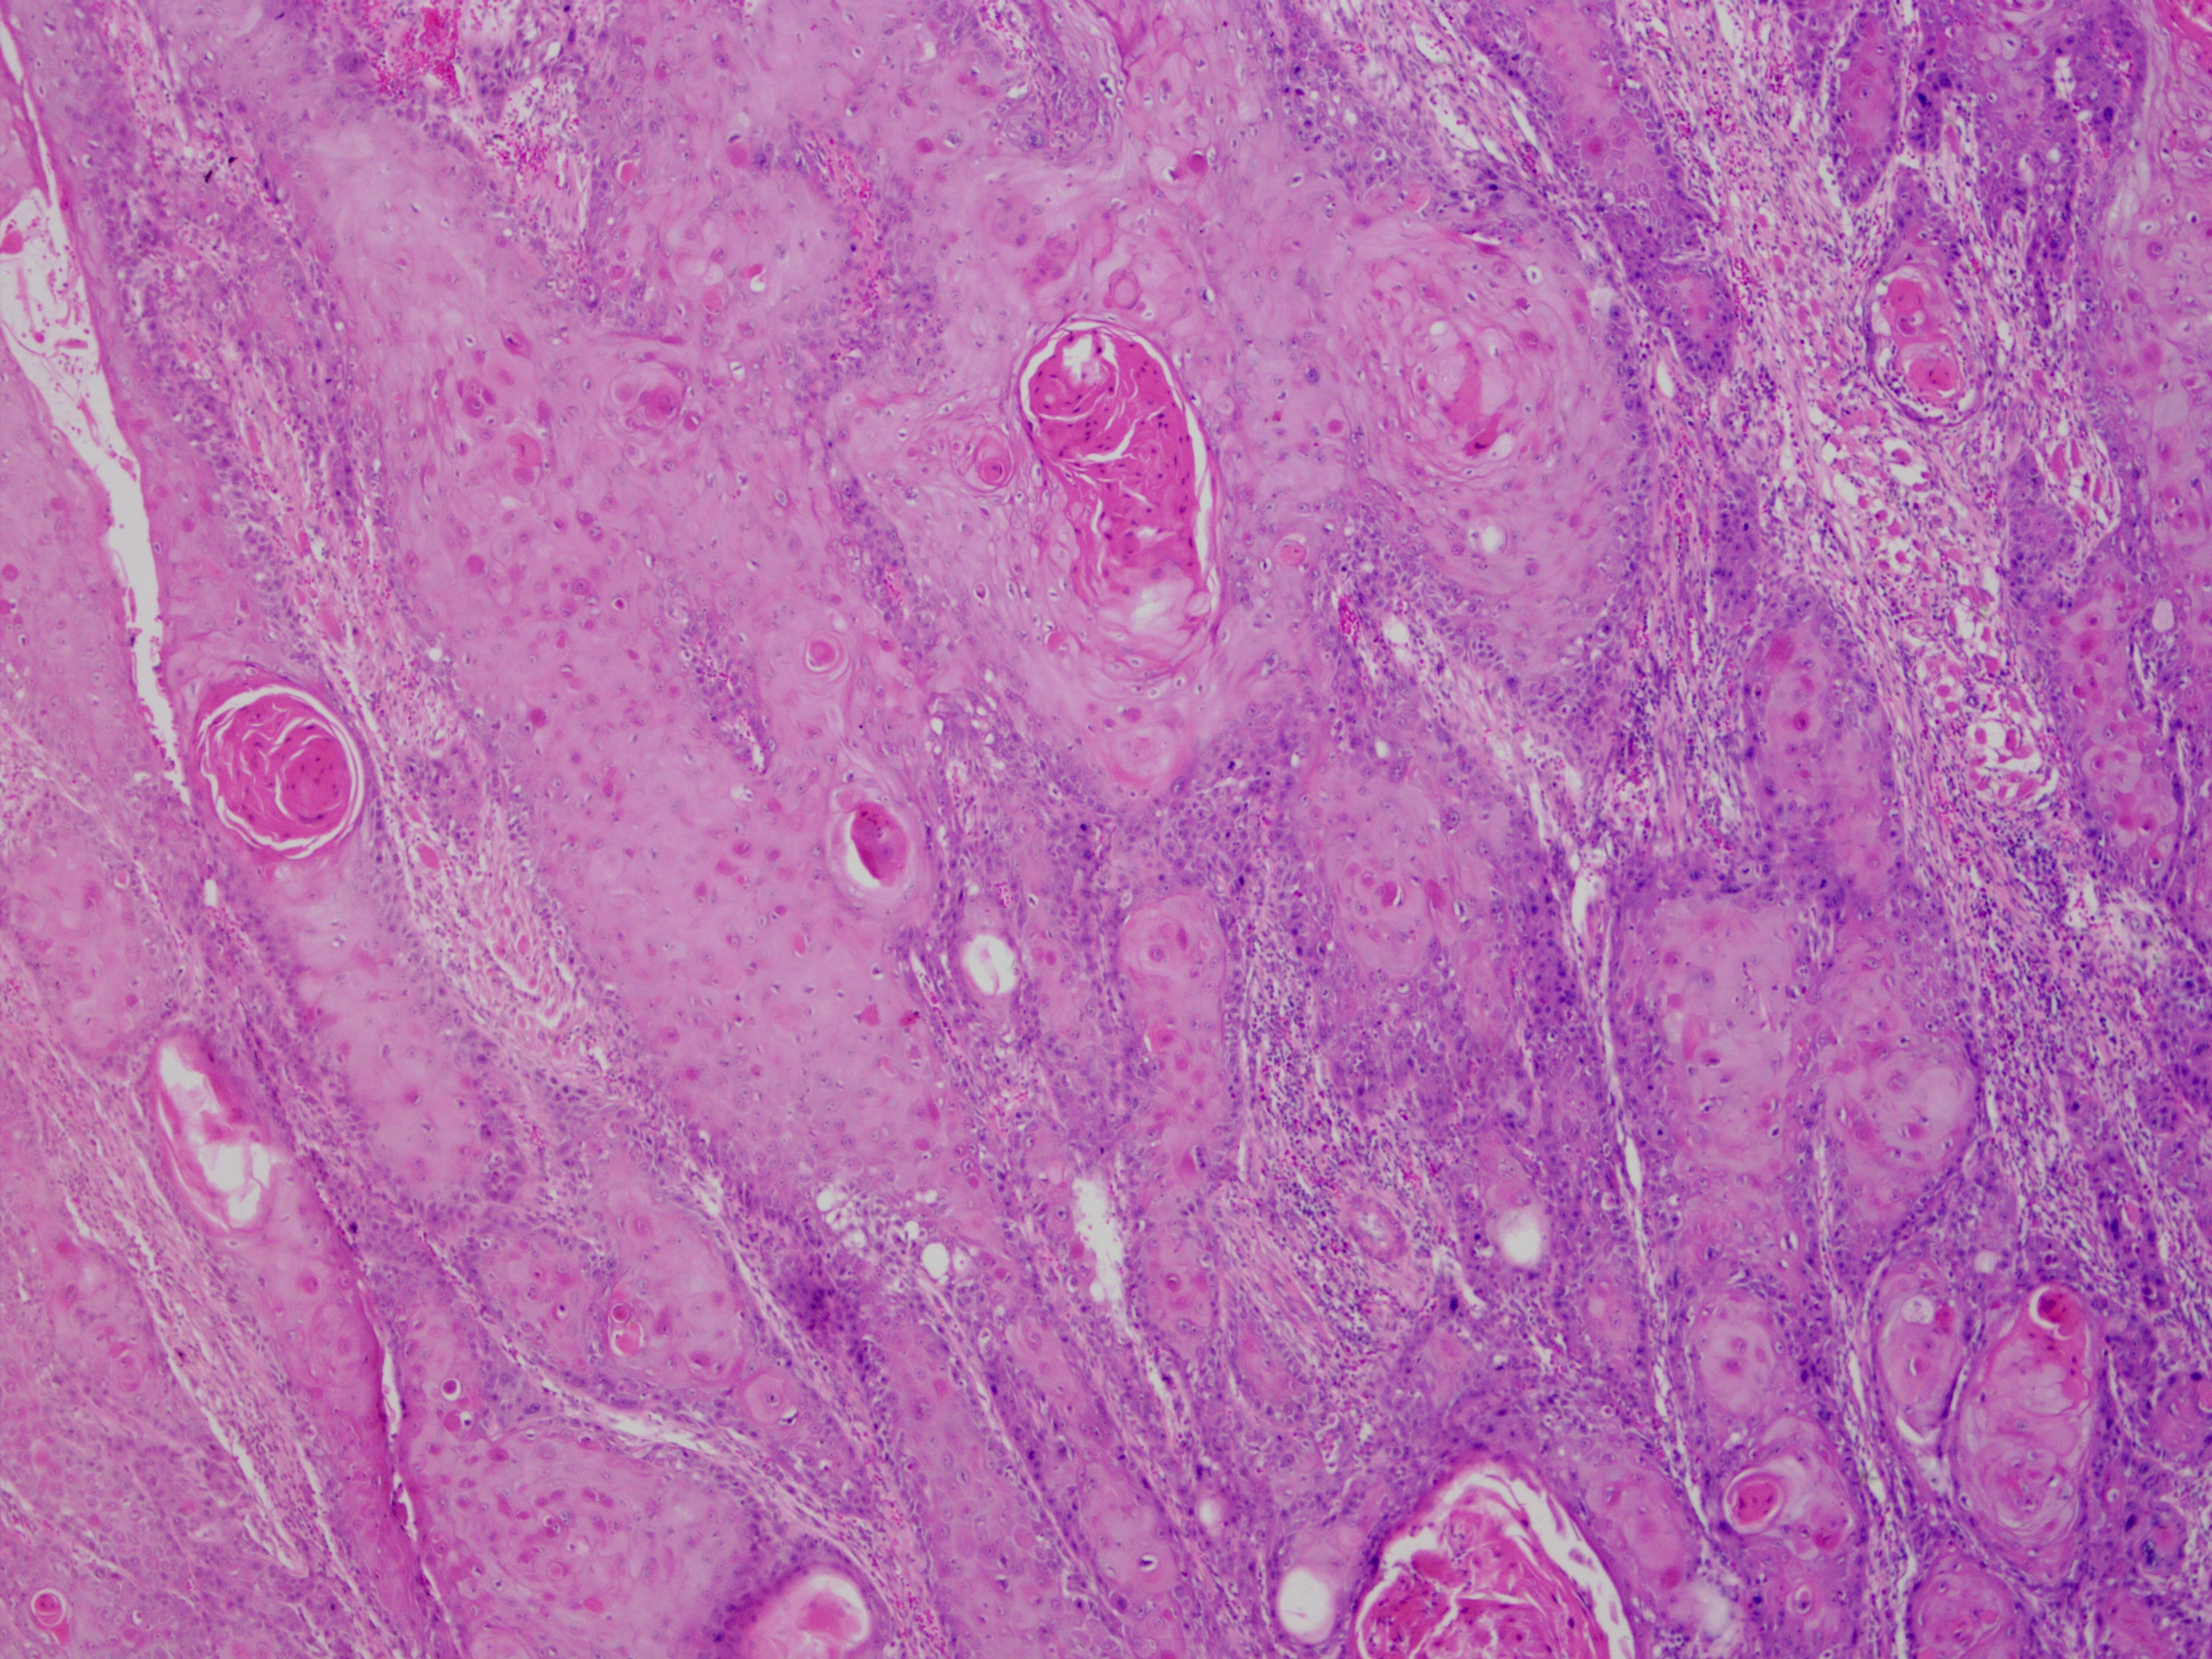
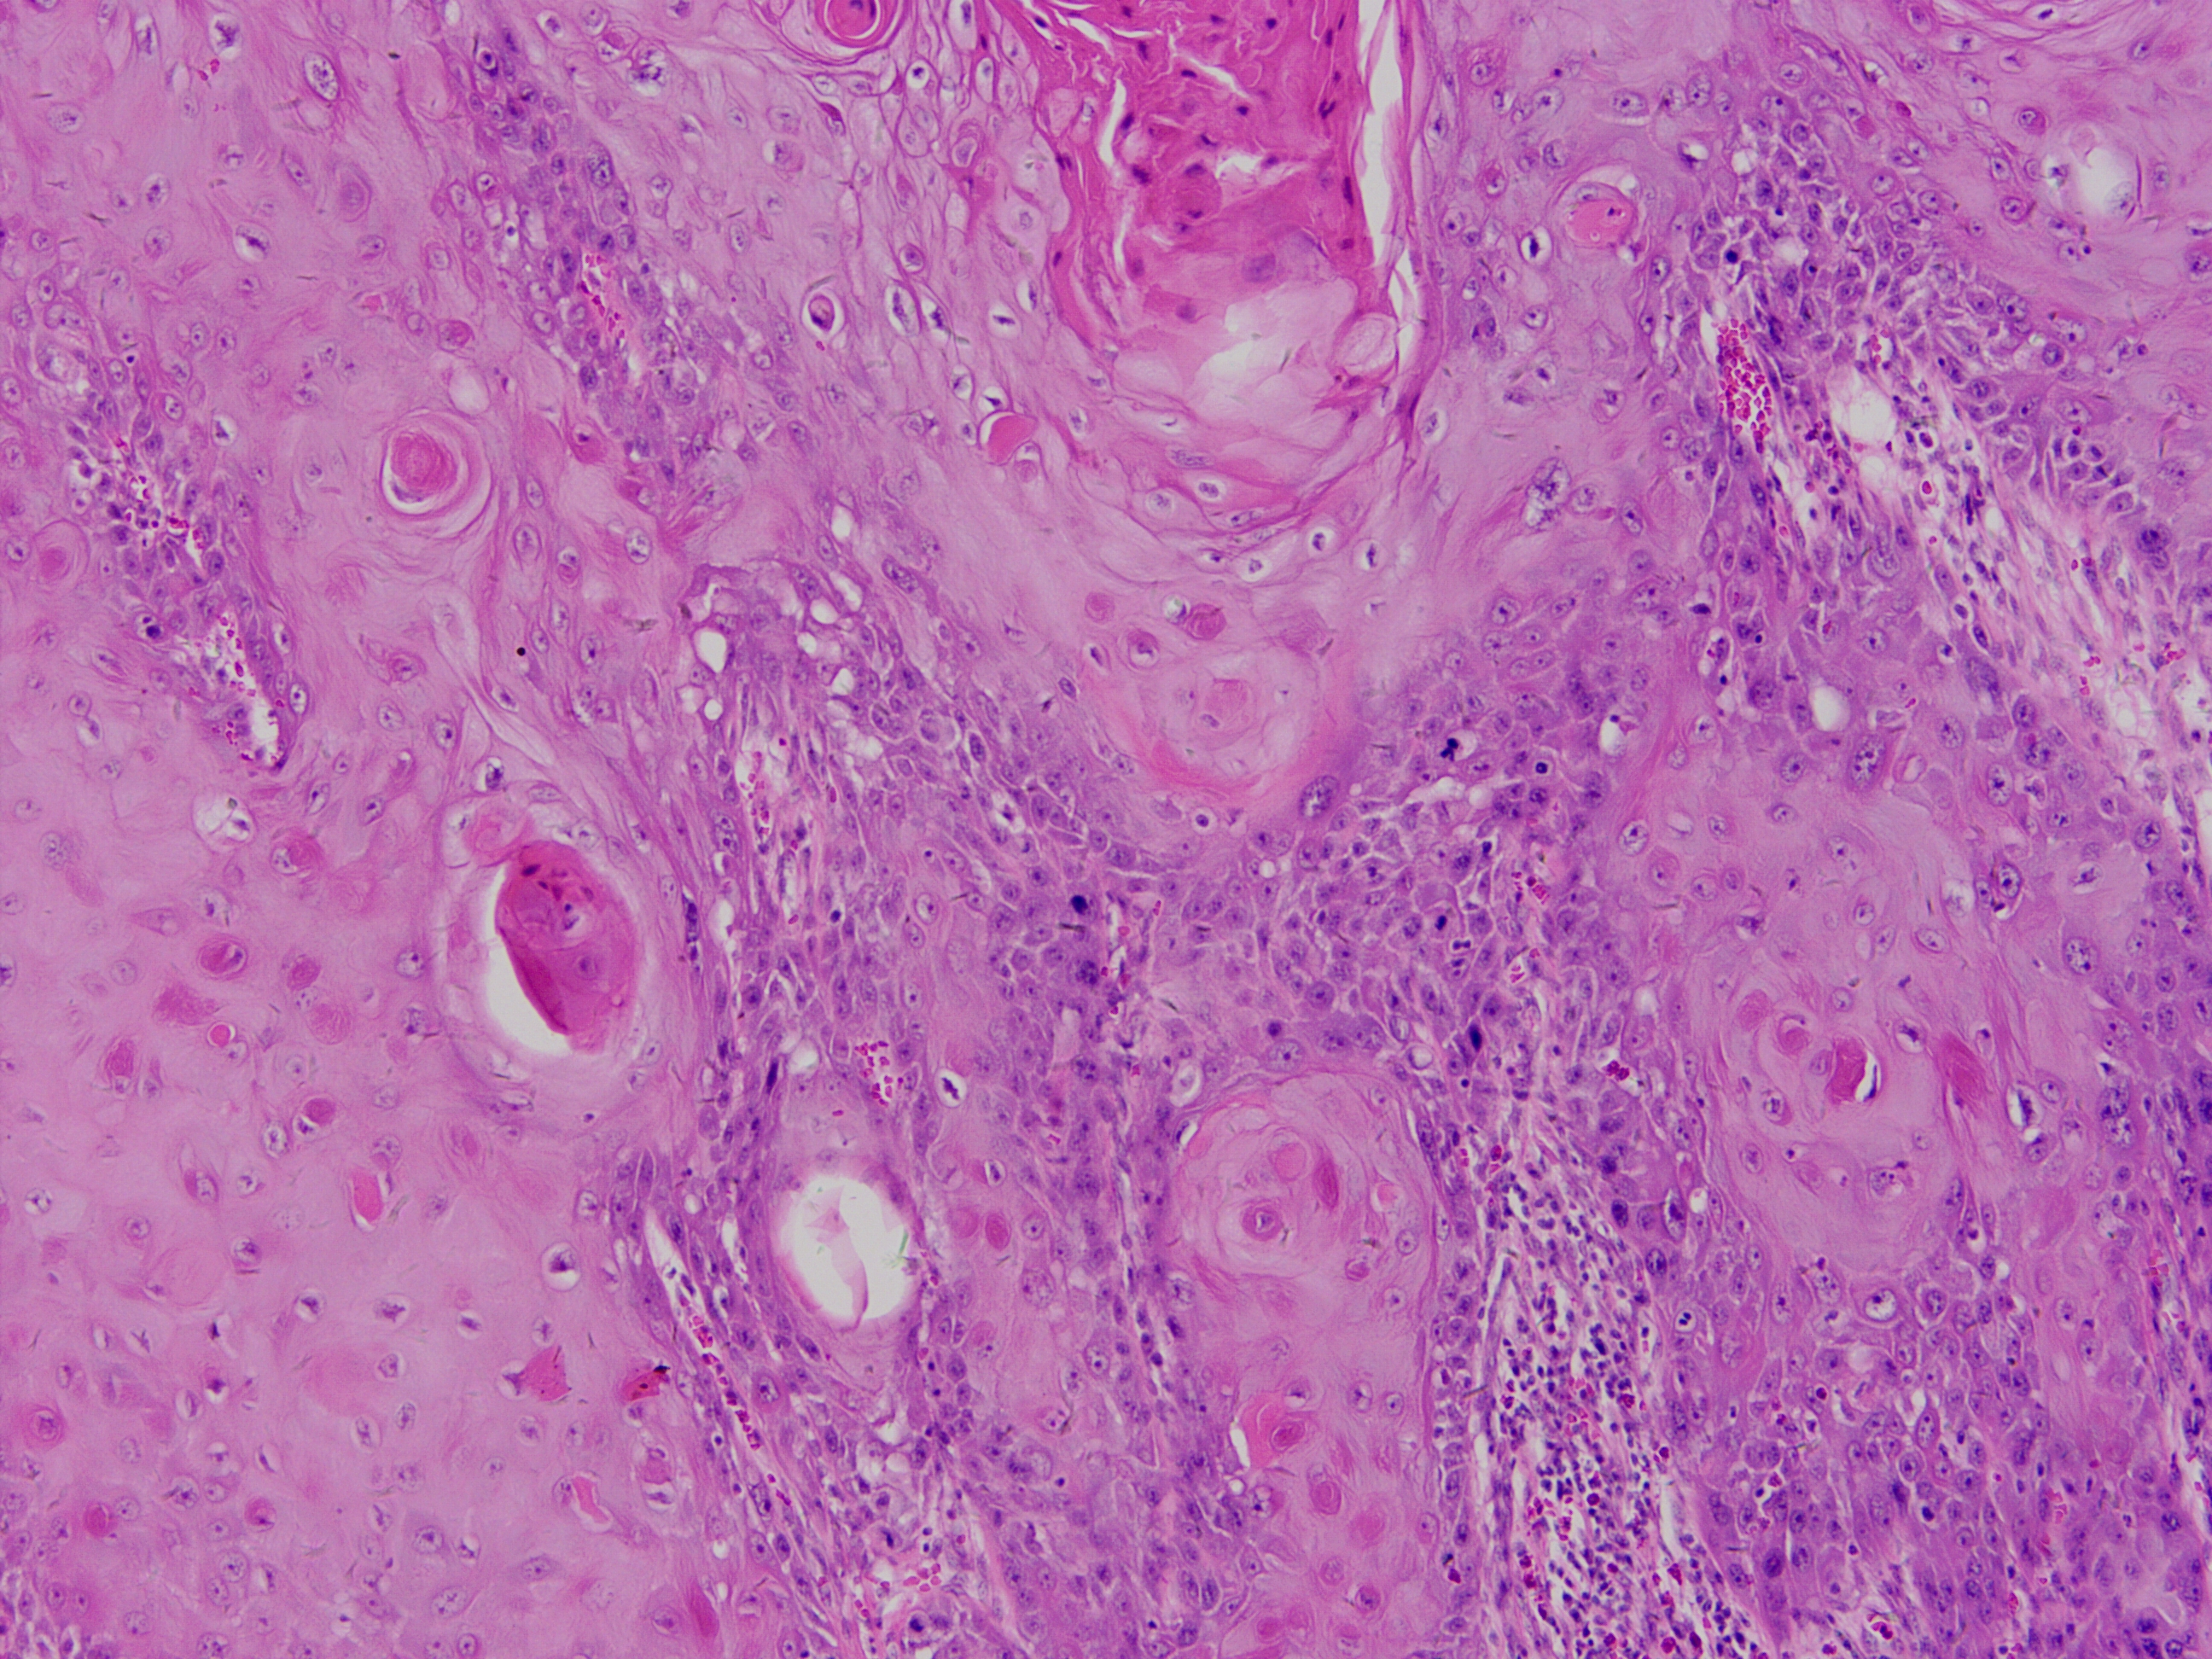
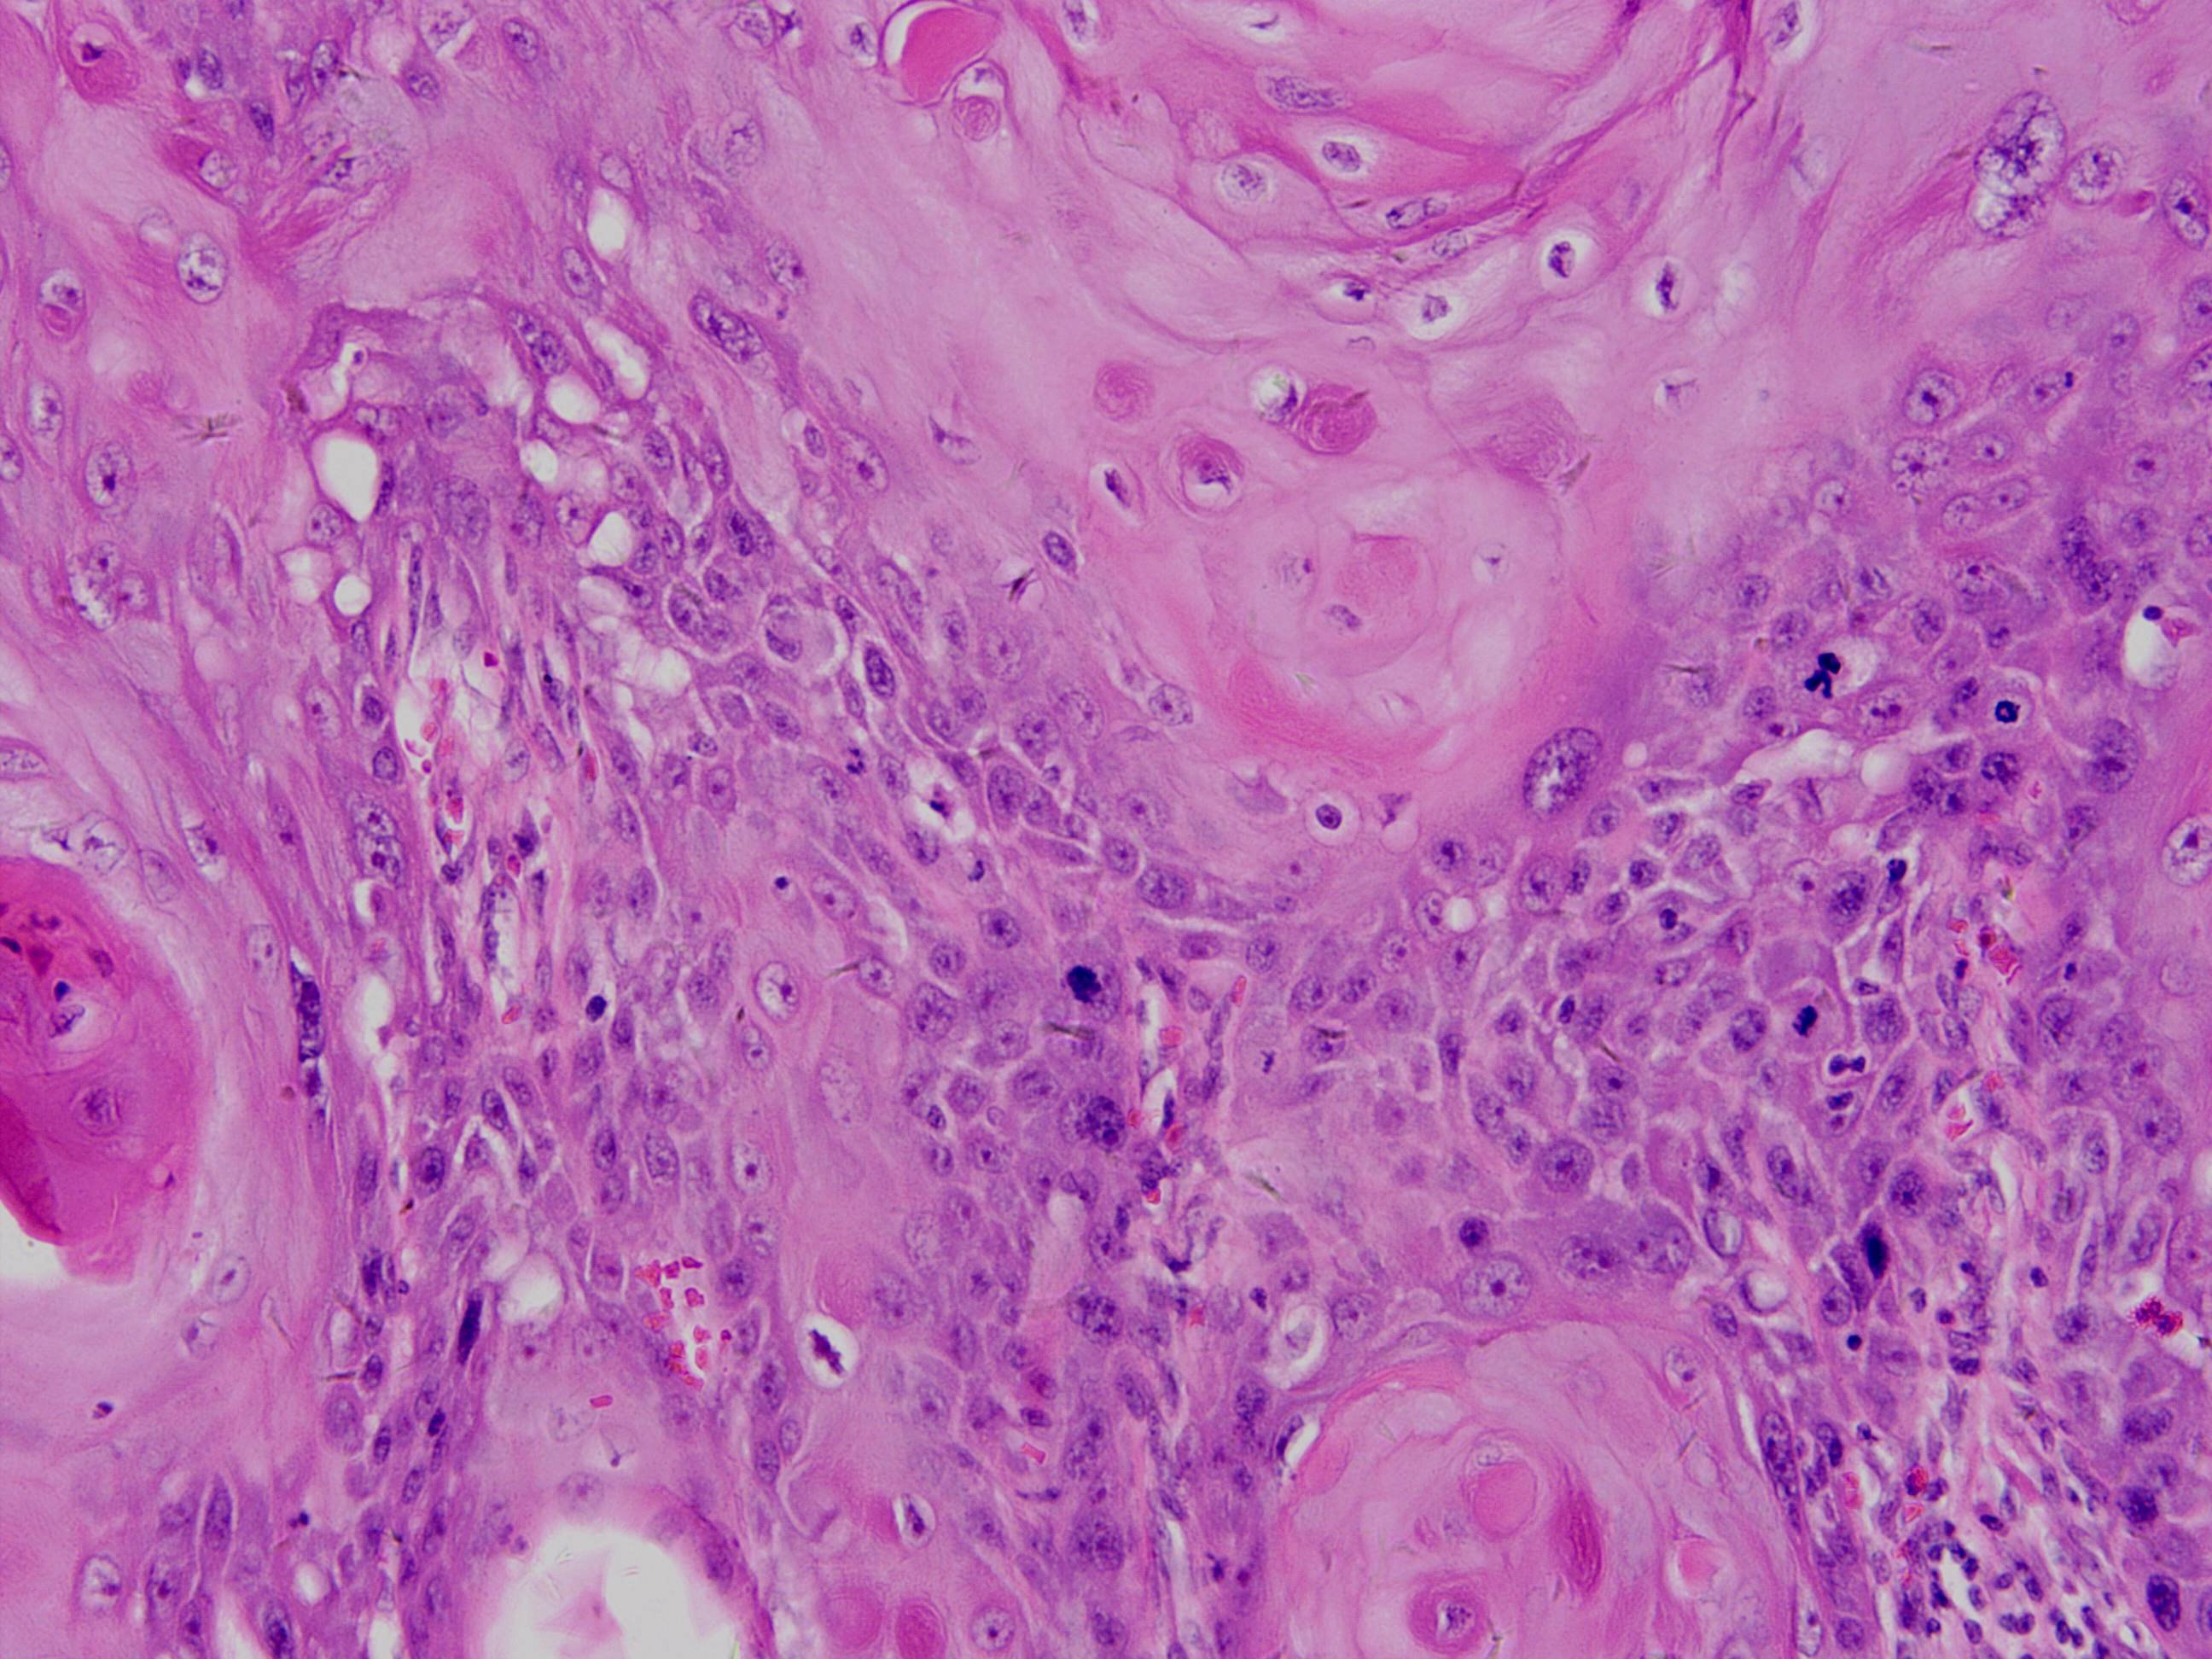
H&E section from the tongue showing the core of the tumor at ×40, ×100 and ×200, in that order.
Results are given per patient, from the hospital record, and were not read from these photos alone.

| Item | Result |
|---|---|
| Diagnosis | squamous cell carcinoma |
| Tumor differentiation | well differentiated |
| Vascular invasion | not recorded |
| Perineural invasion (PNI) | not recorded |
| Regional lymph node metastasis | not recorded |
| Resection margin | negative |